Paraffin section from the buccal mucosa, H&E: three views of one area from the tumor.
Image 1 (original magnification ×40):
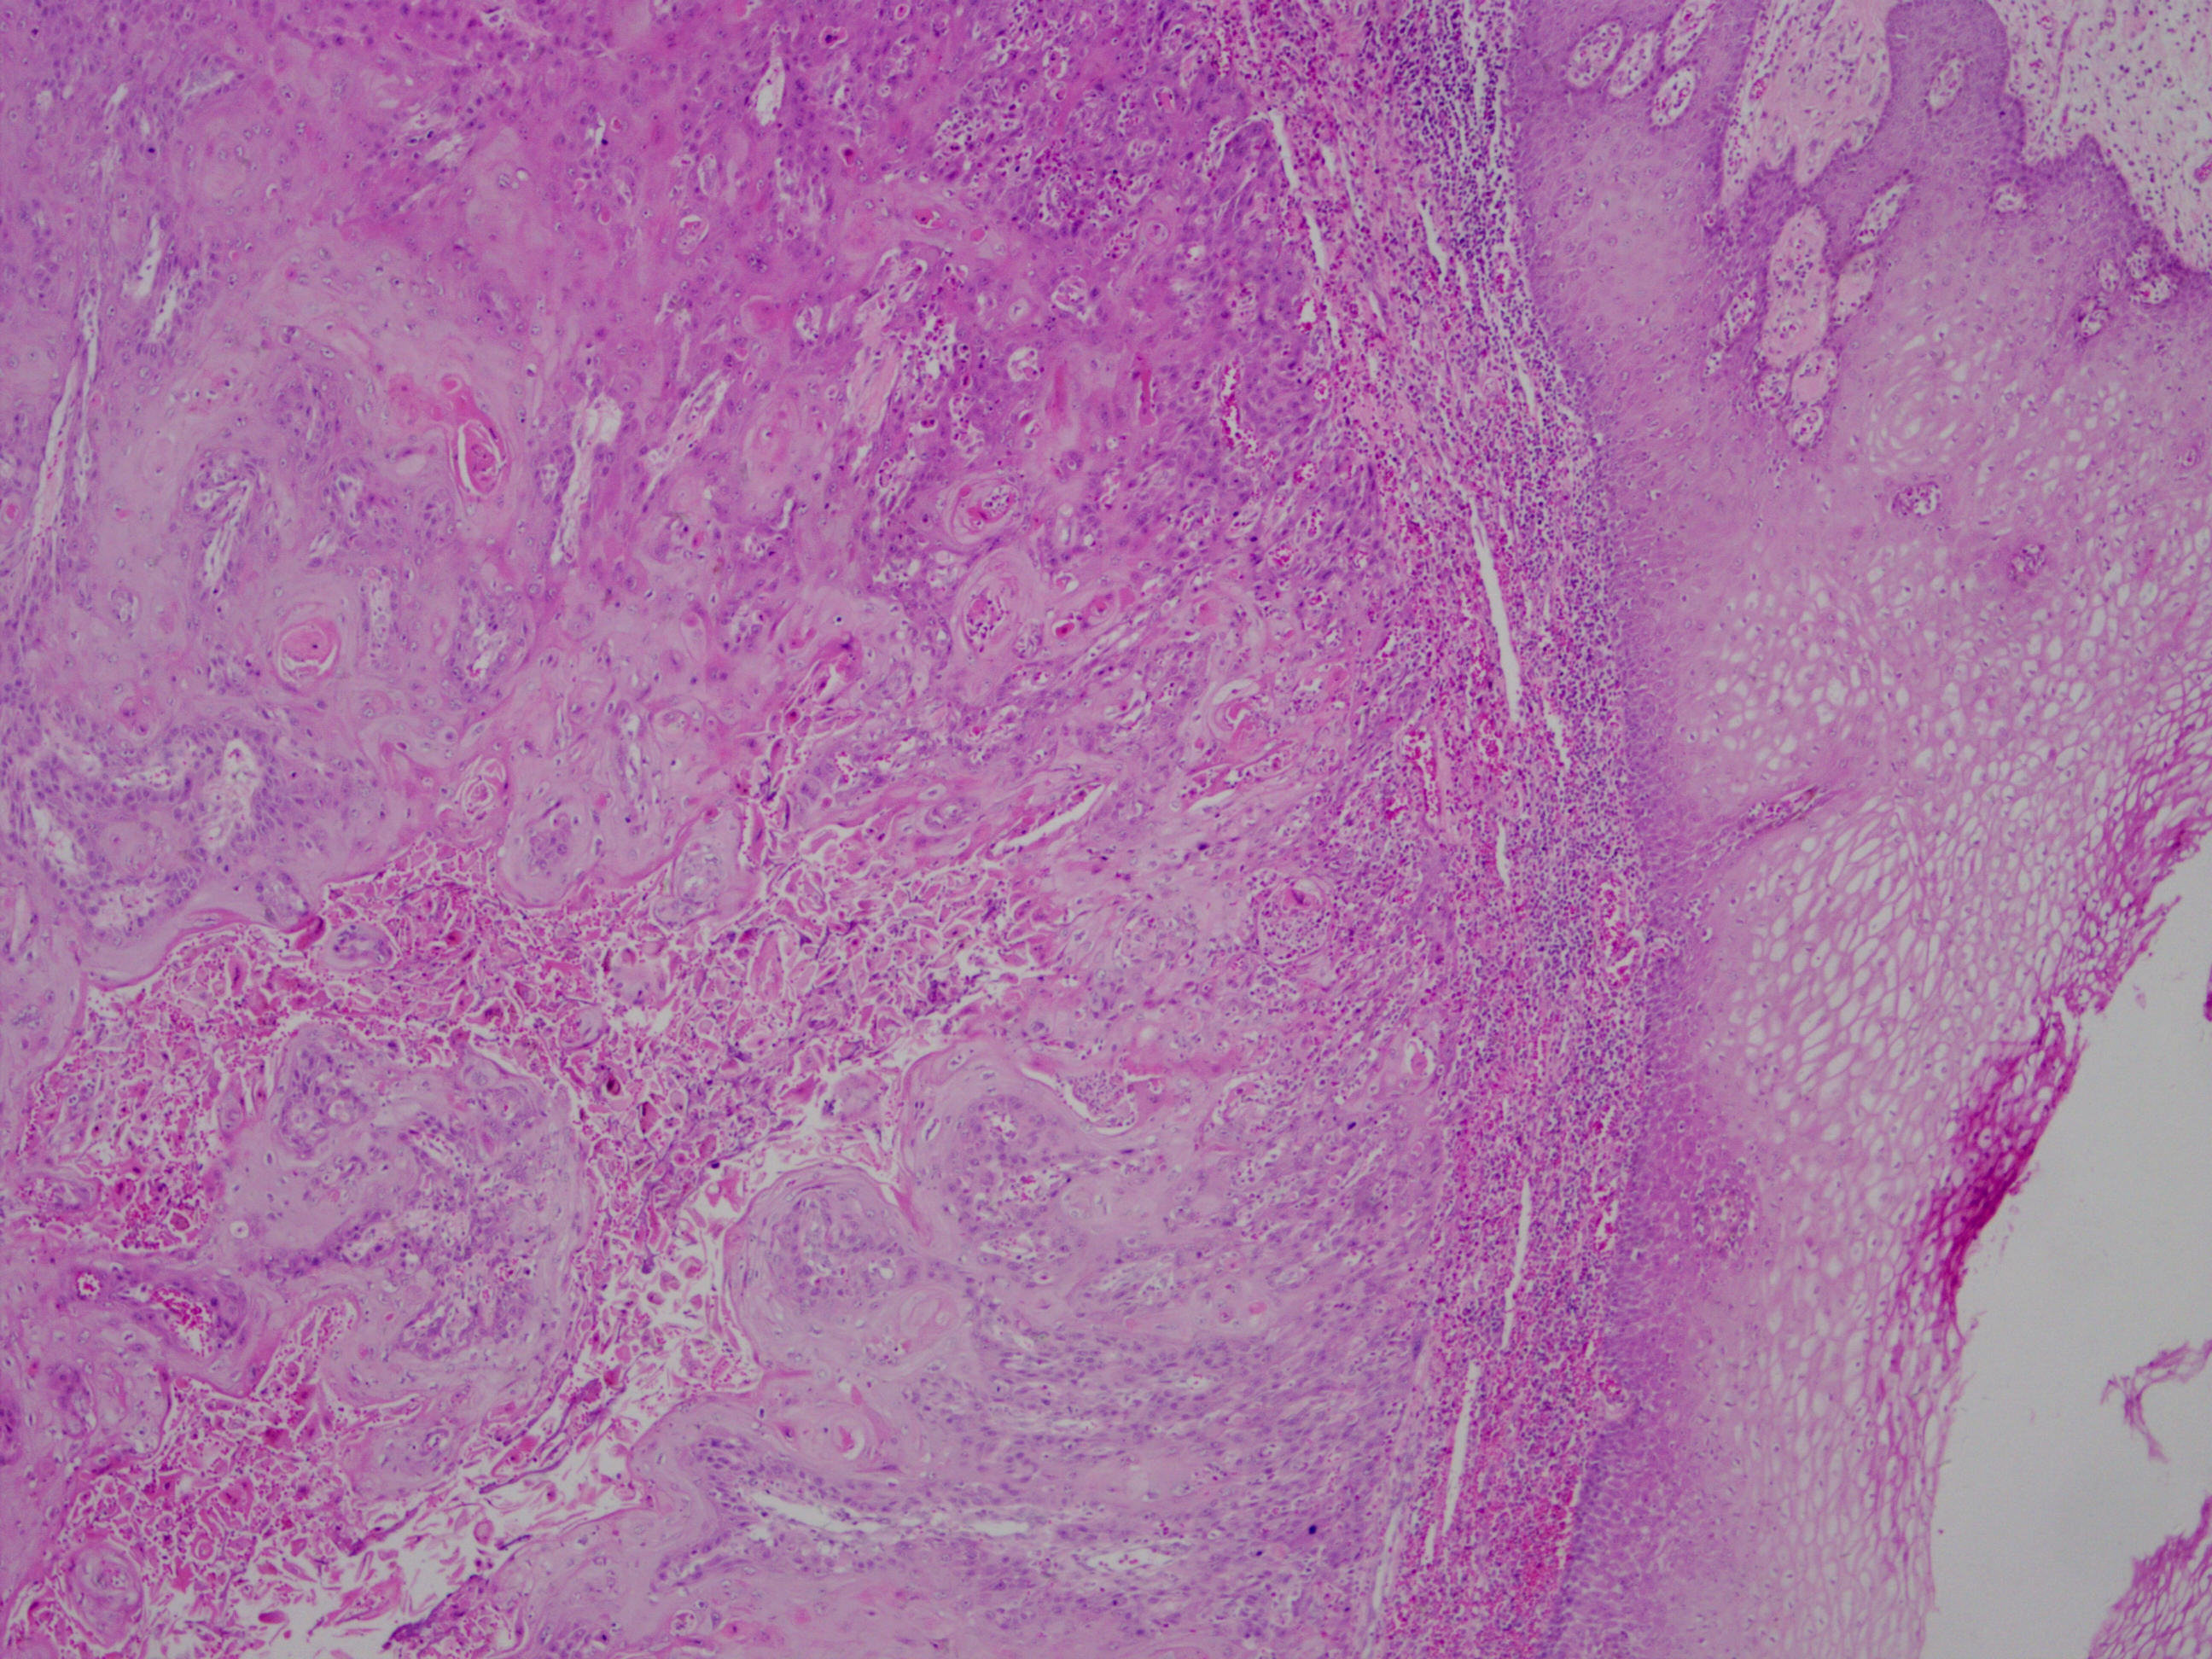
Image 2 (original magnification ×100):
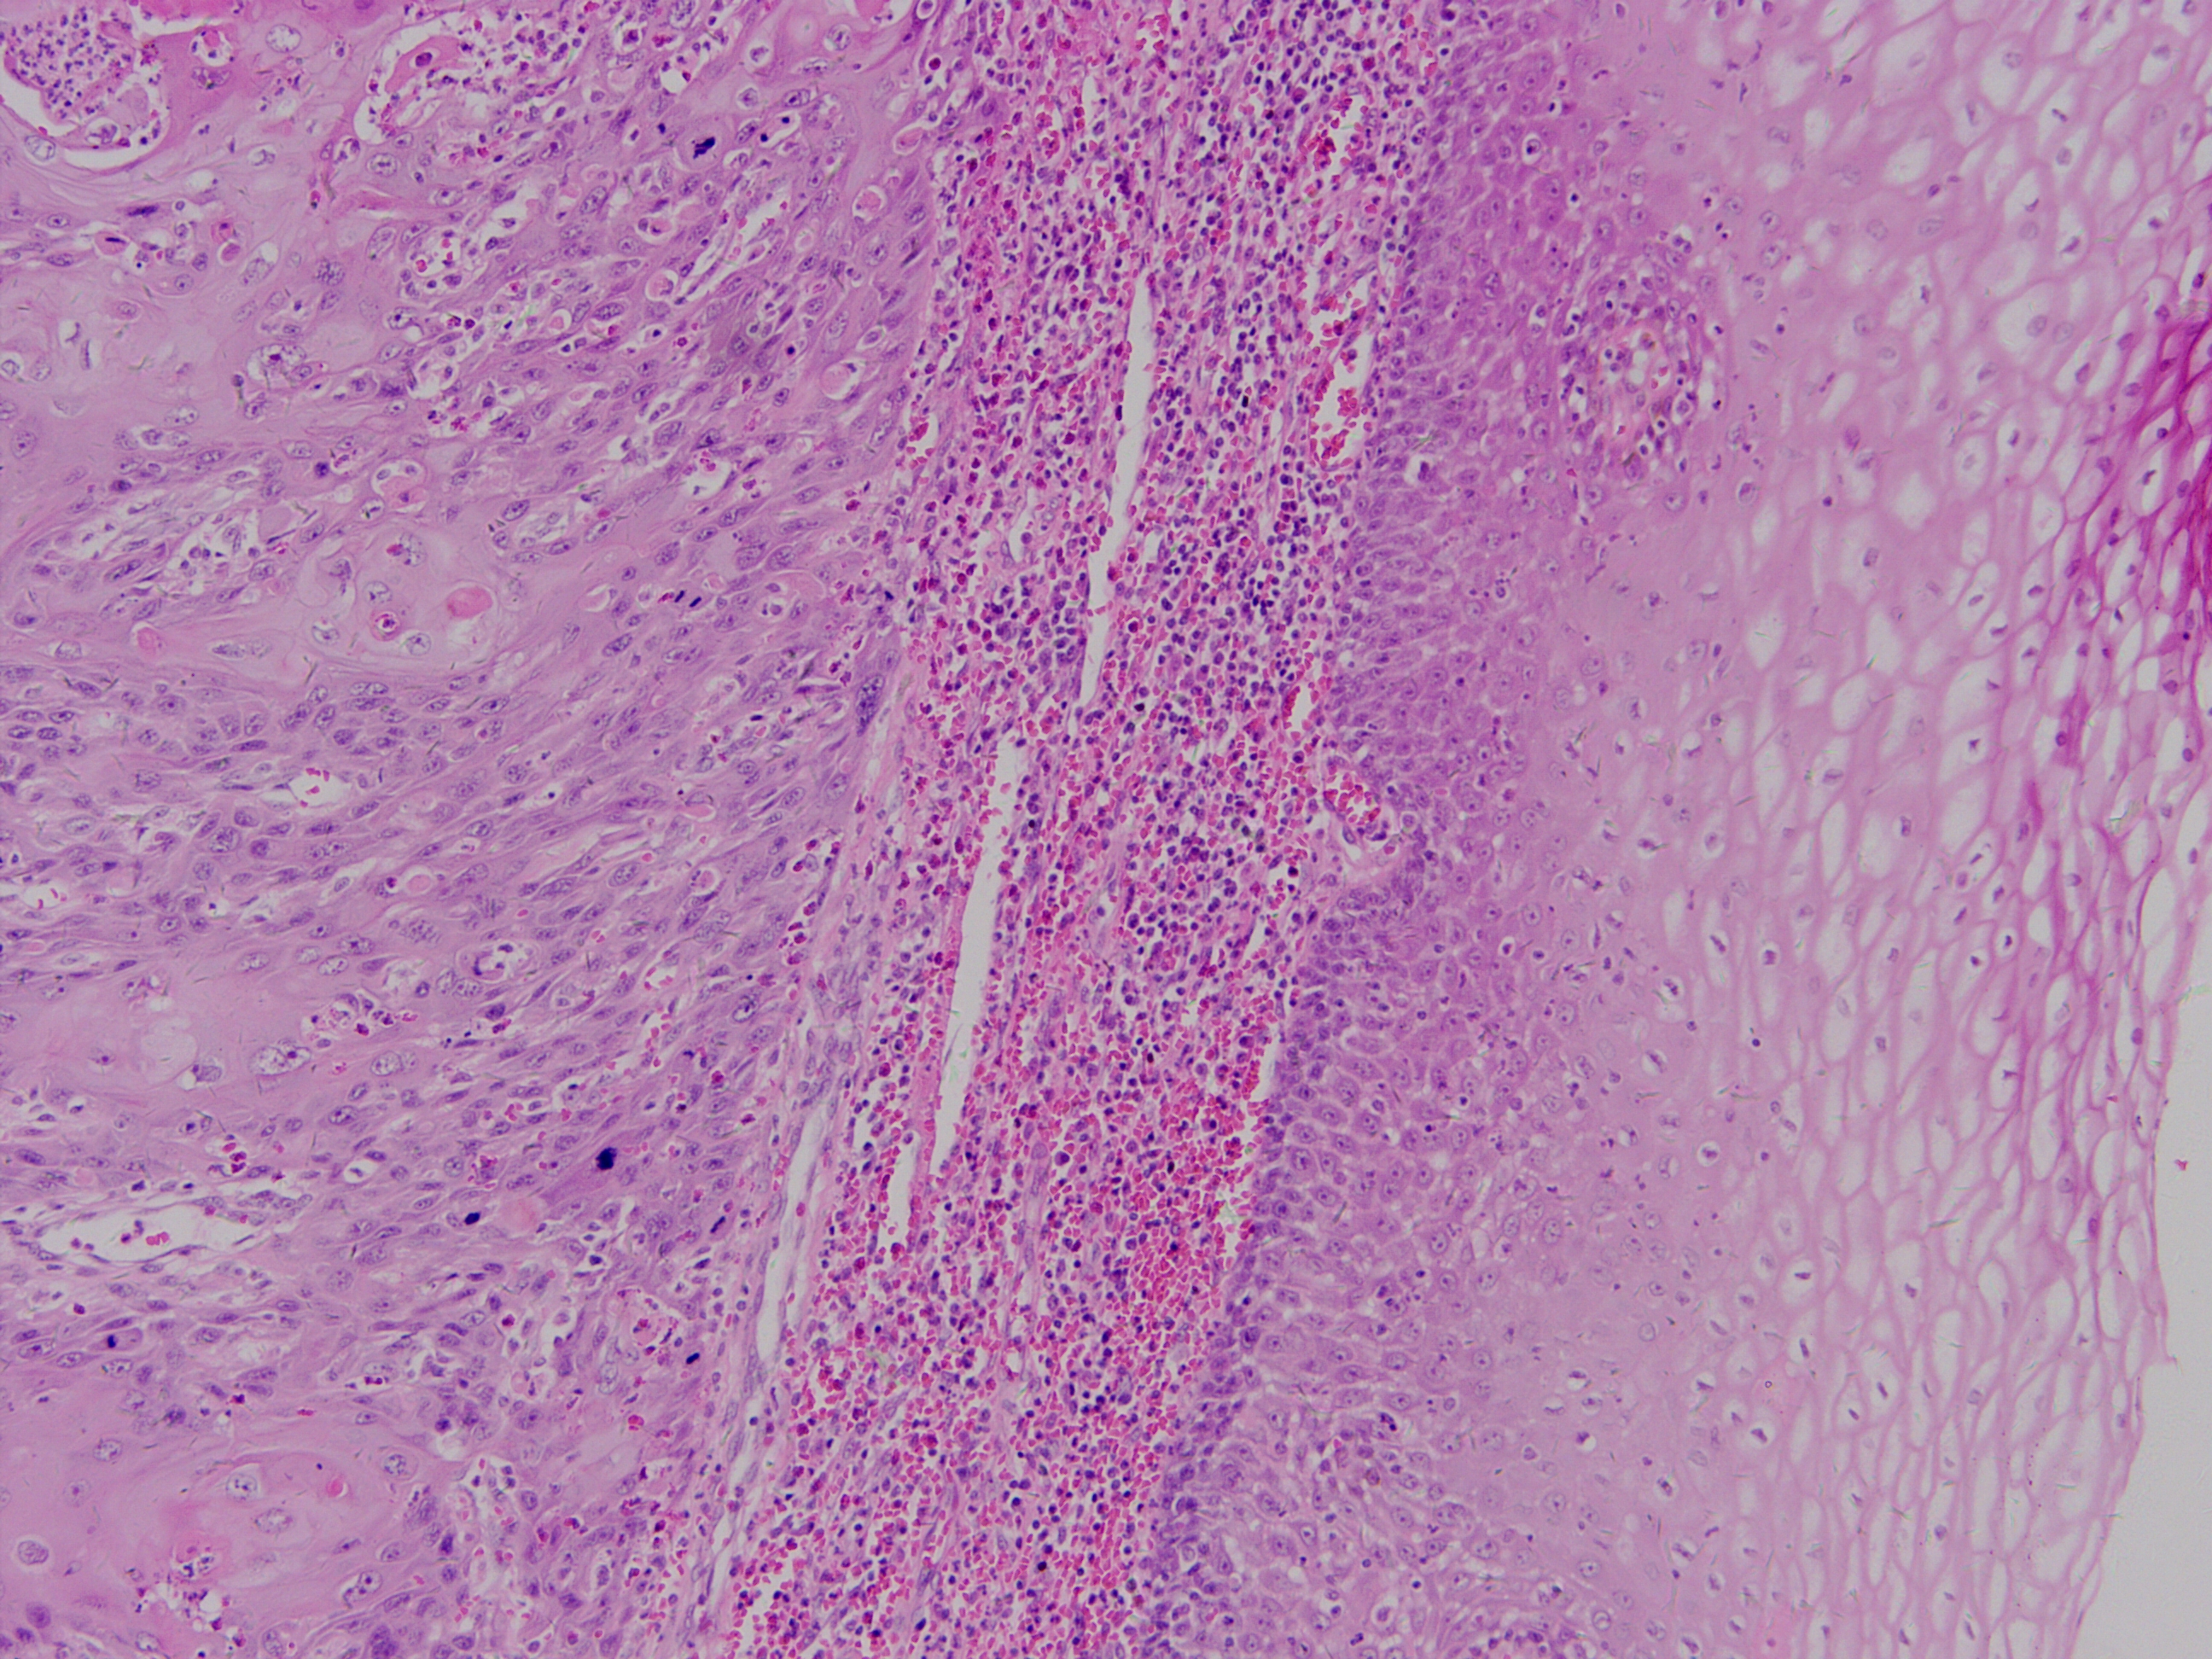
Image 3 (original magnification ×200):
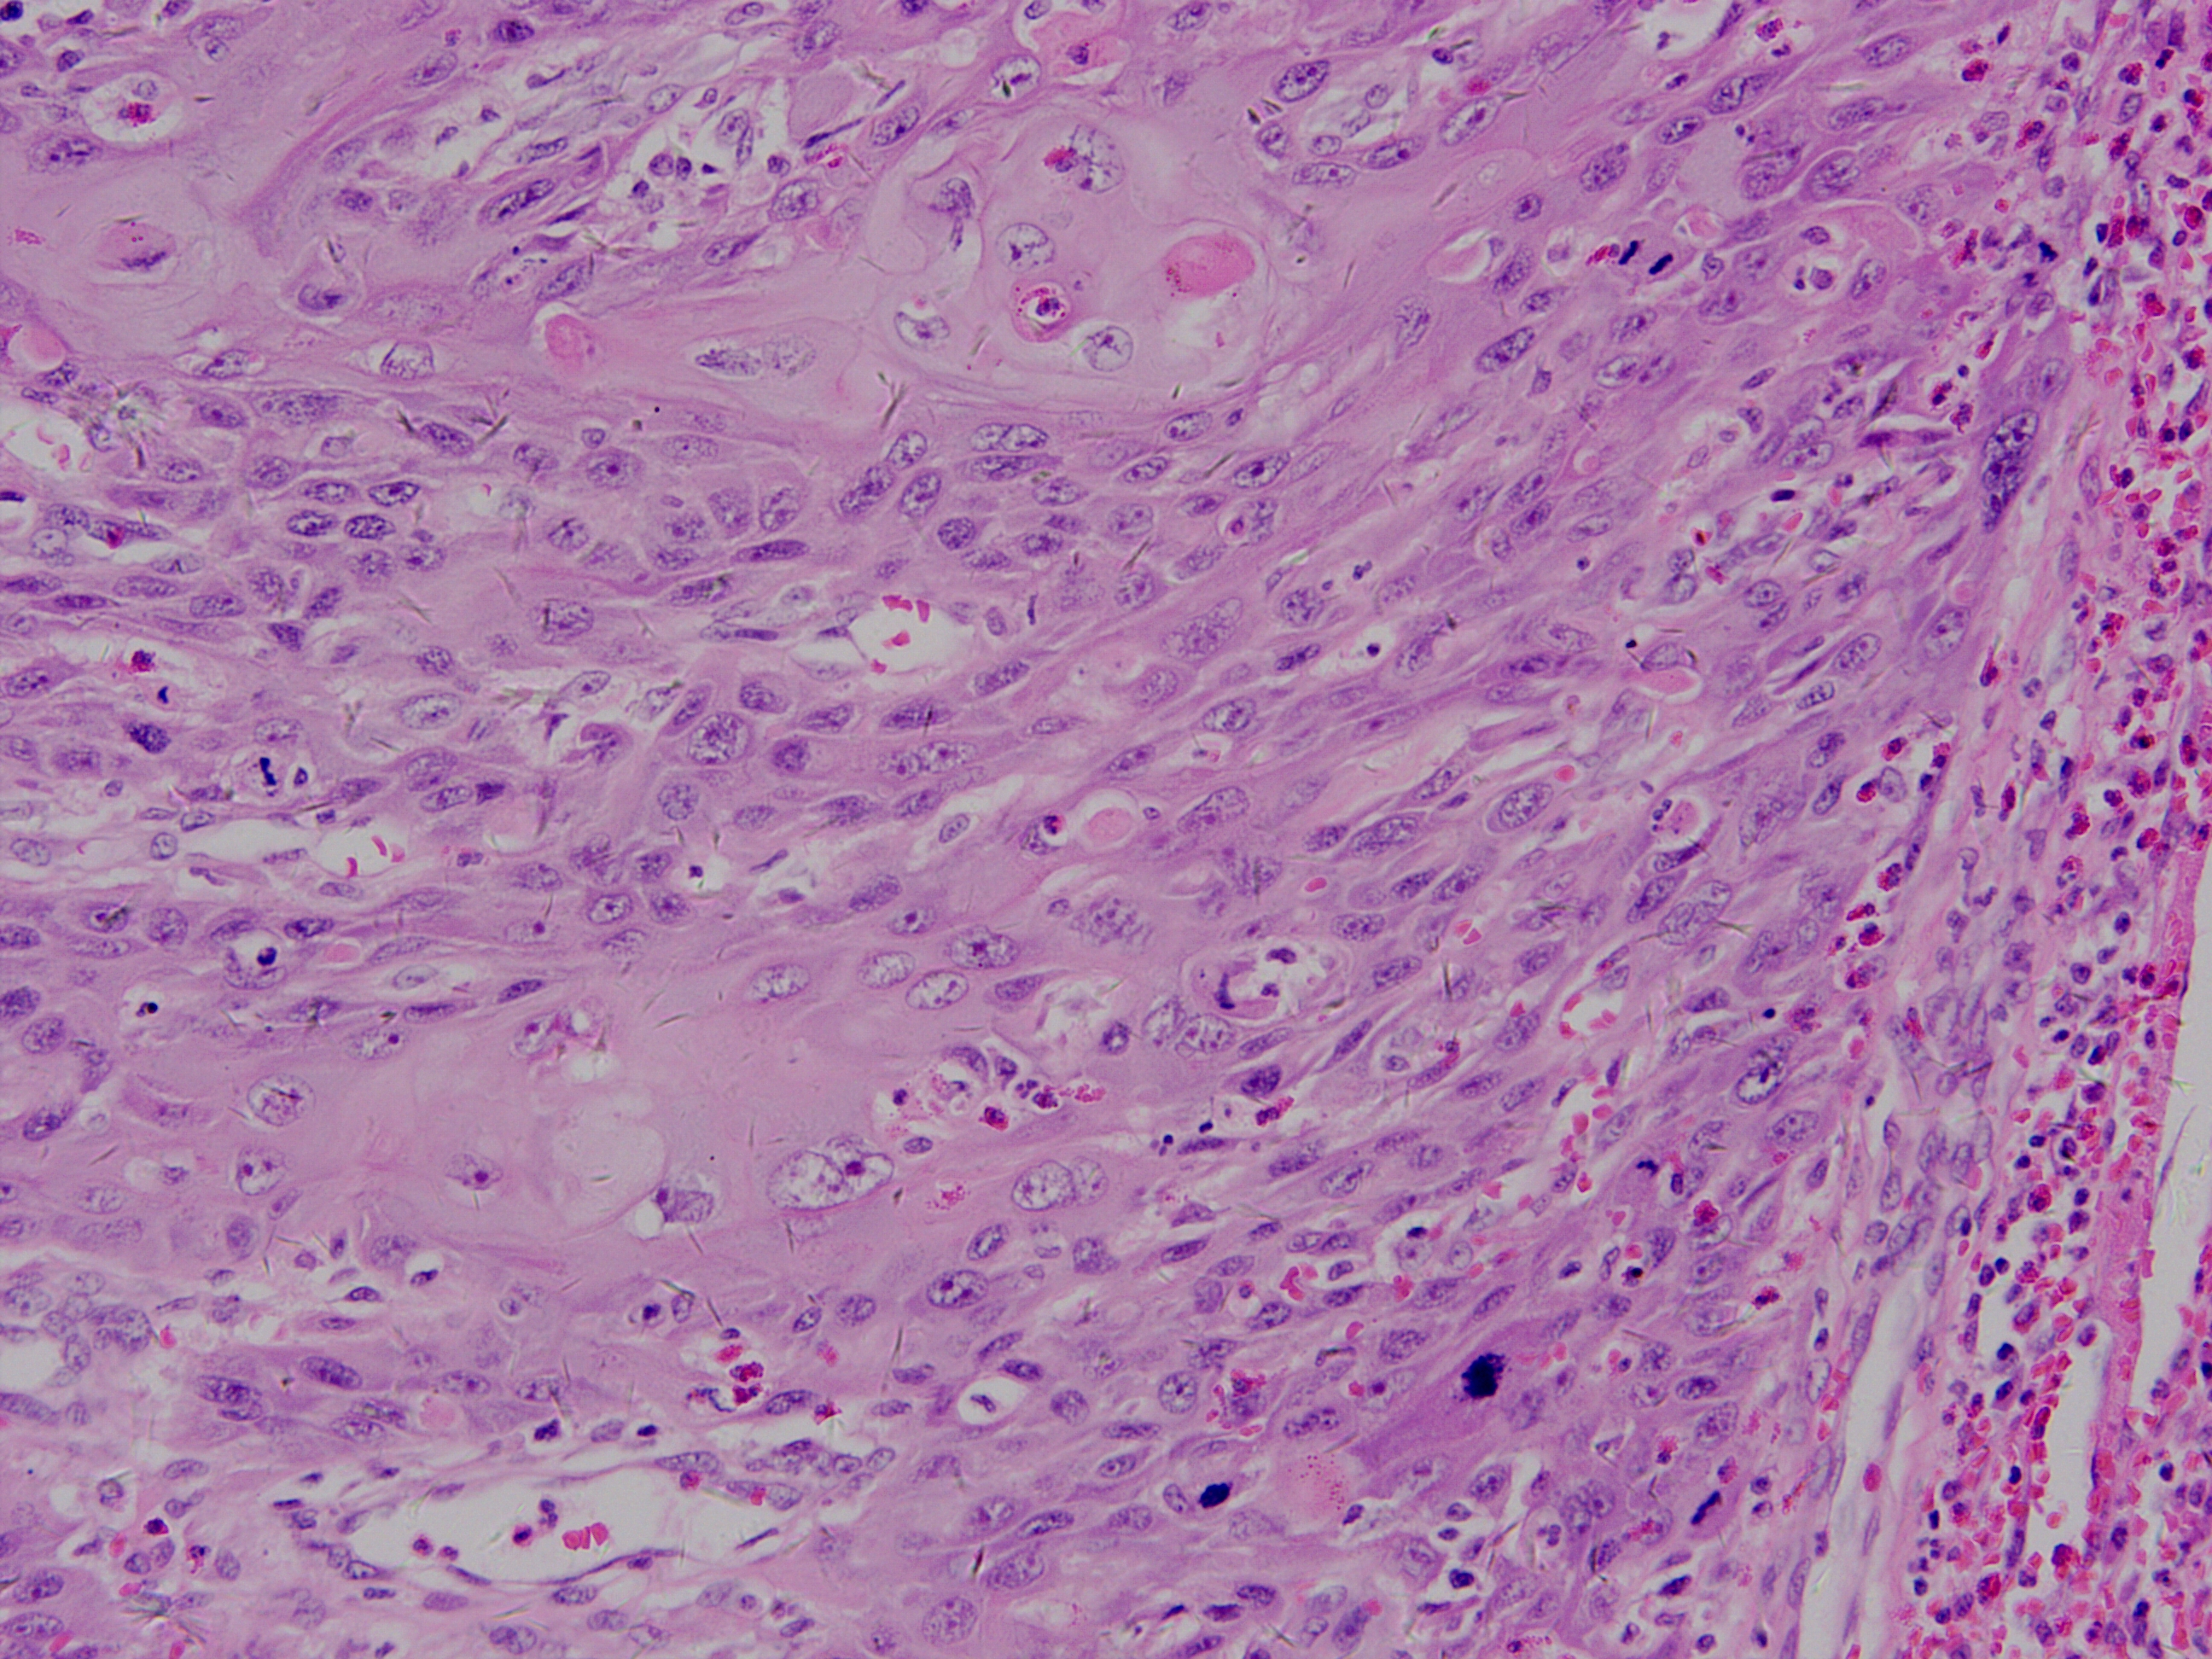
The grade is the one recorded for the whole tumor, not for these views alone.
Diagnosis: squamous cell carcinoma
Differentiation: well differentiated